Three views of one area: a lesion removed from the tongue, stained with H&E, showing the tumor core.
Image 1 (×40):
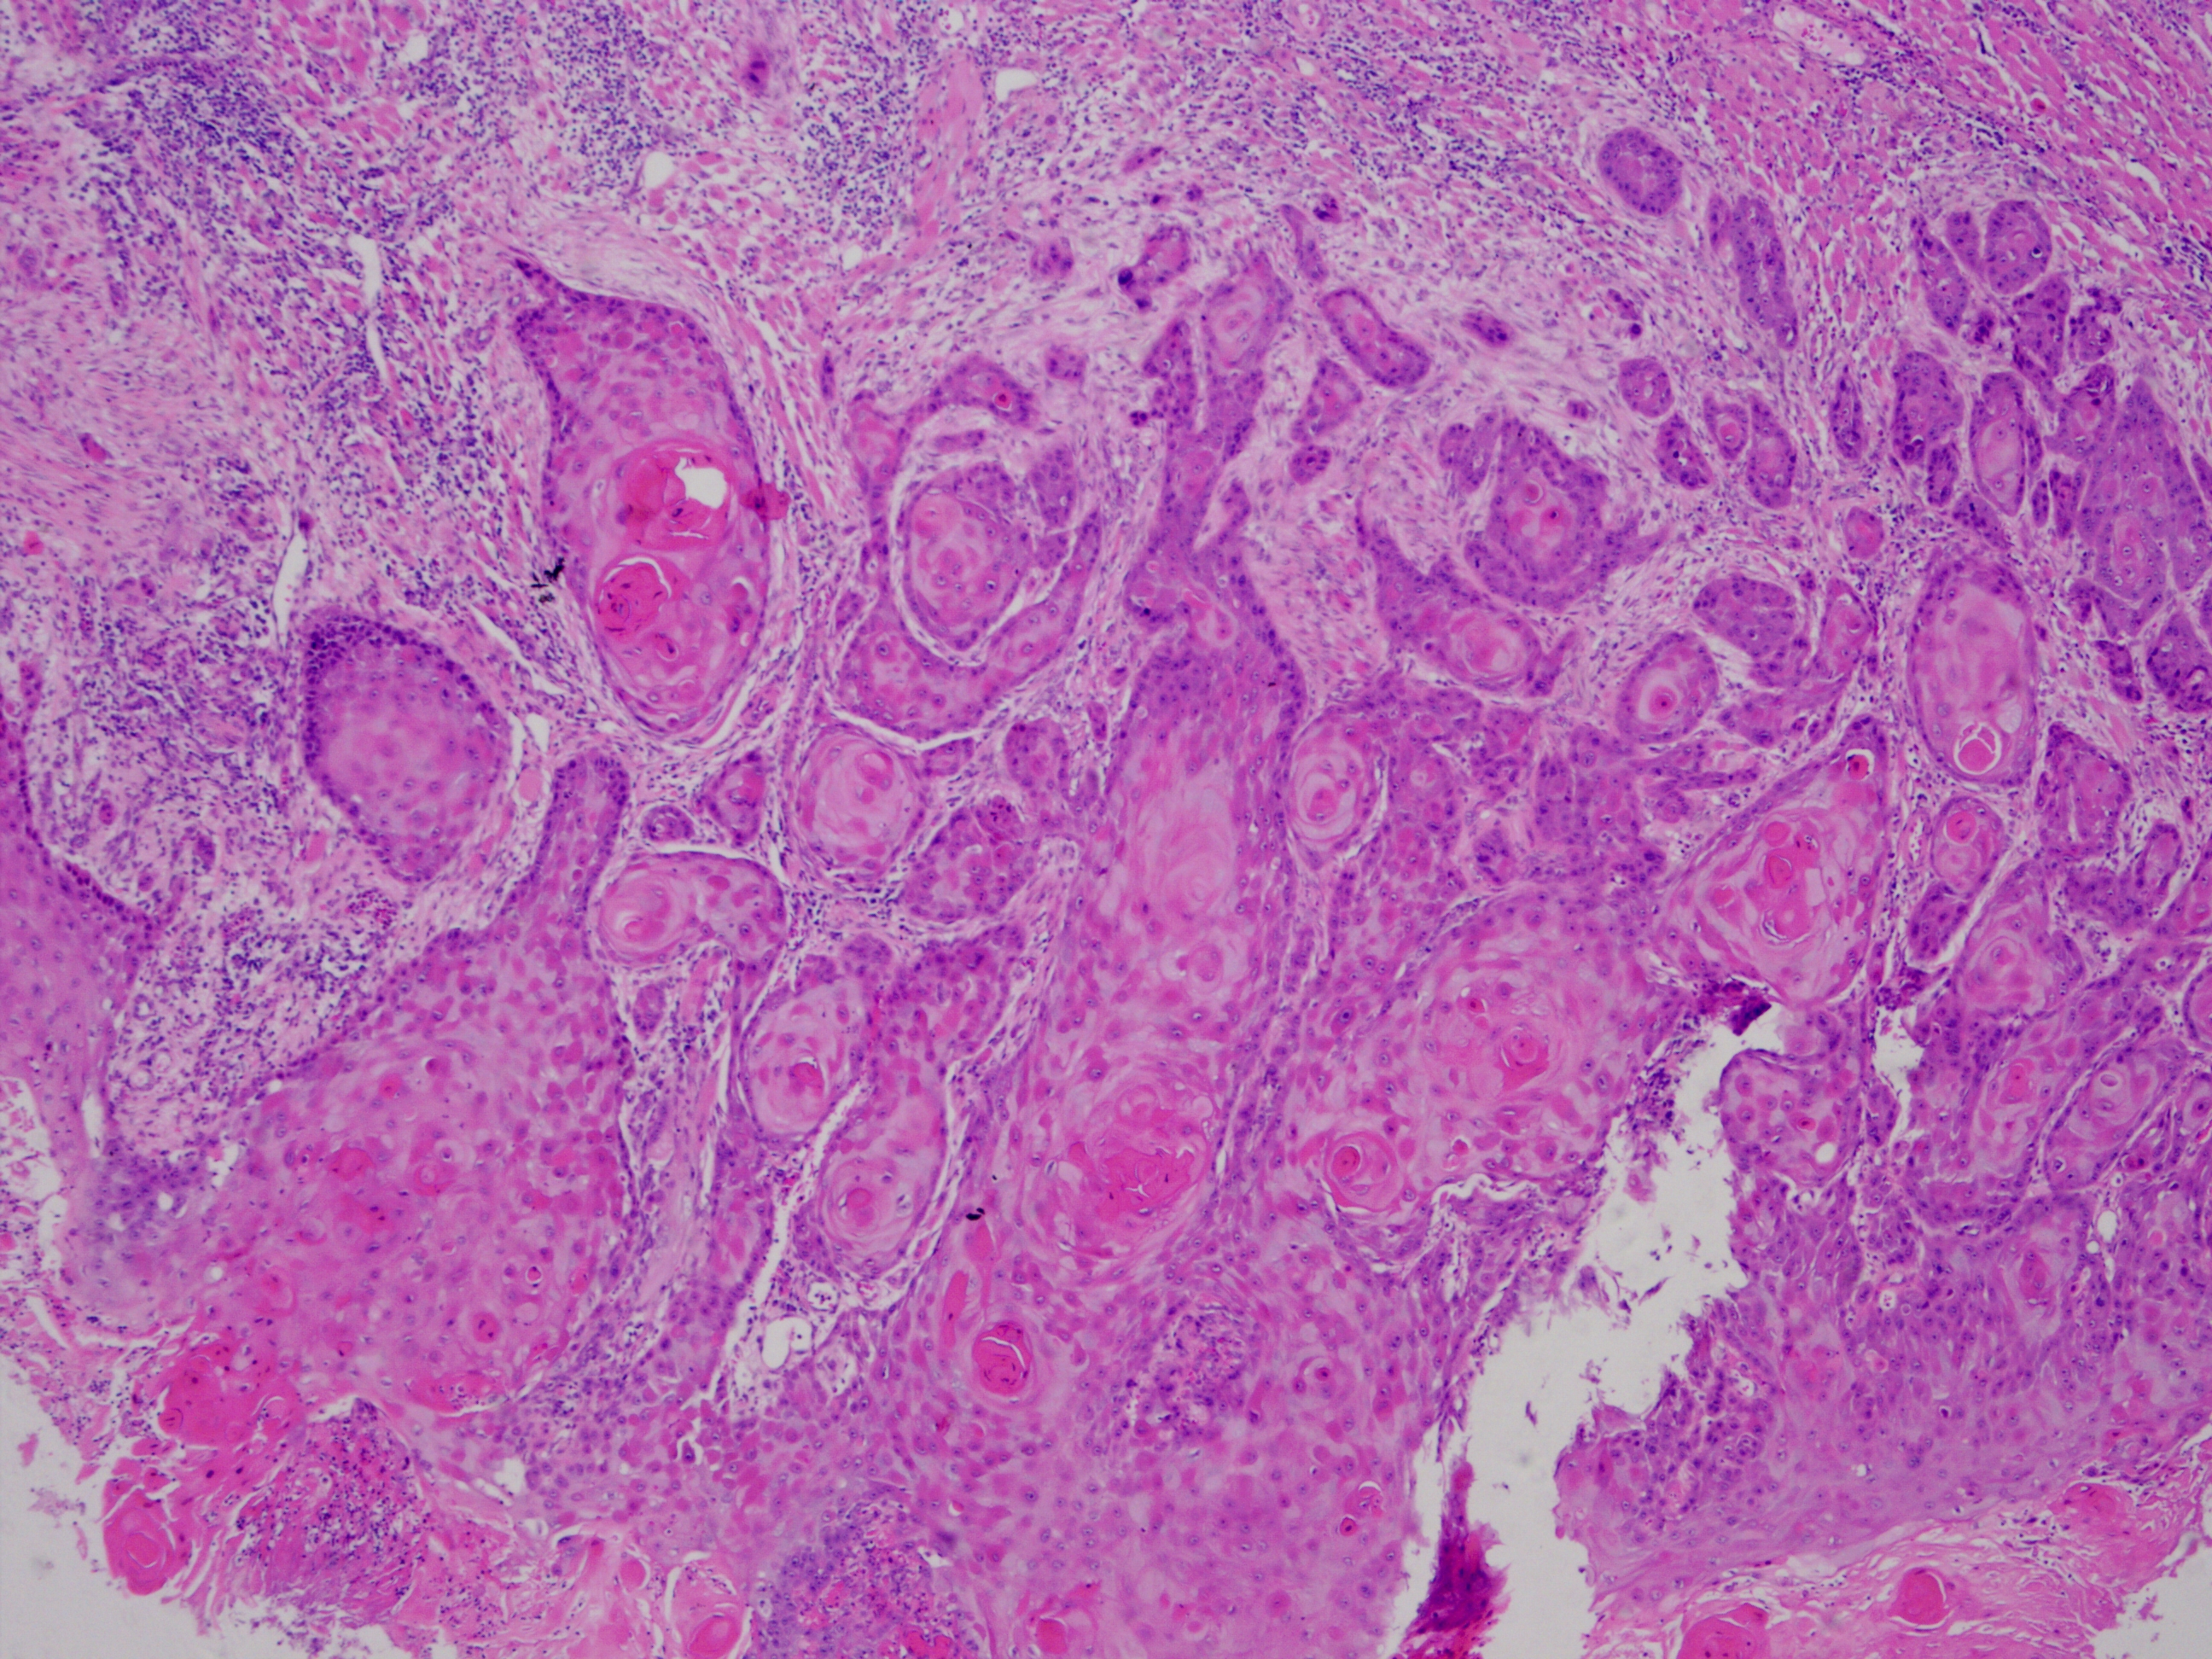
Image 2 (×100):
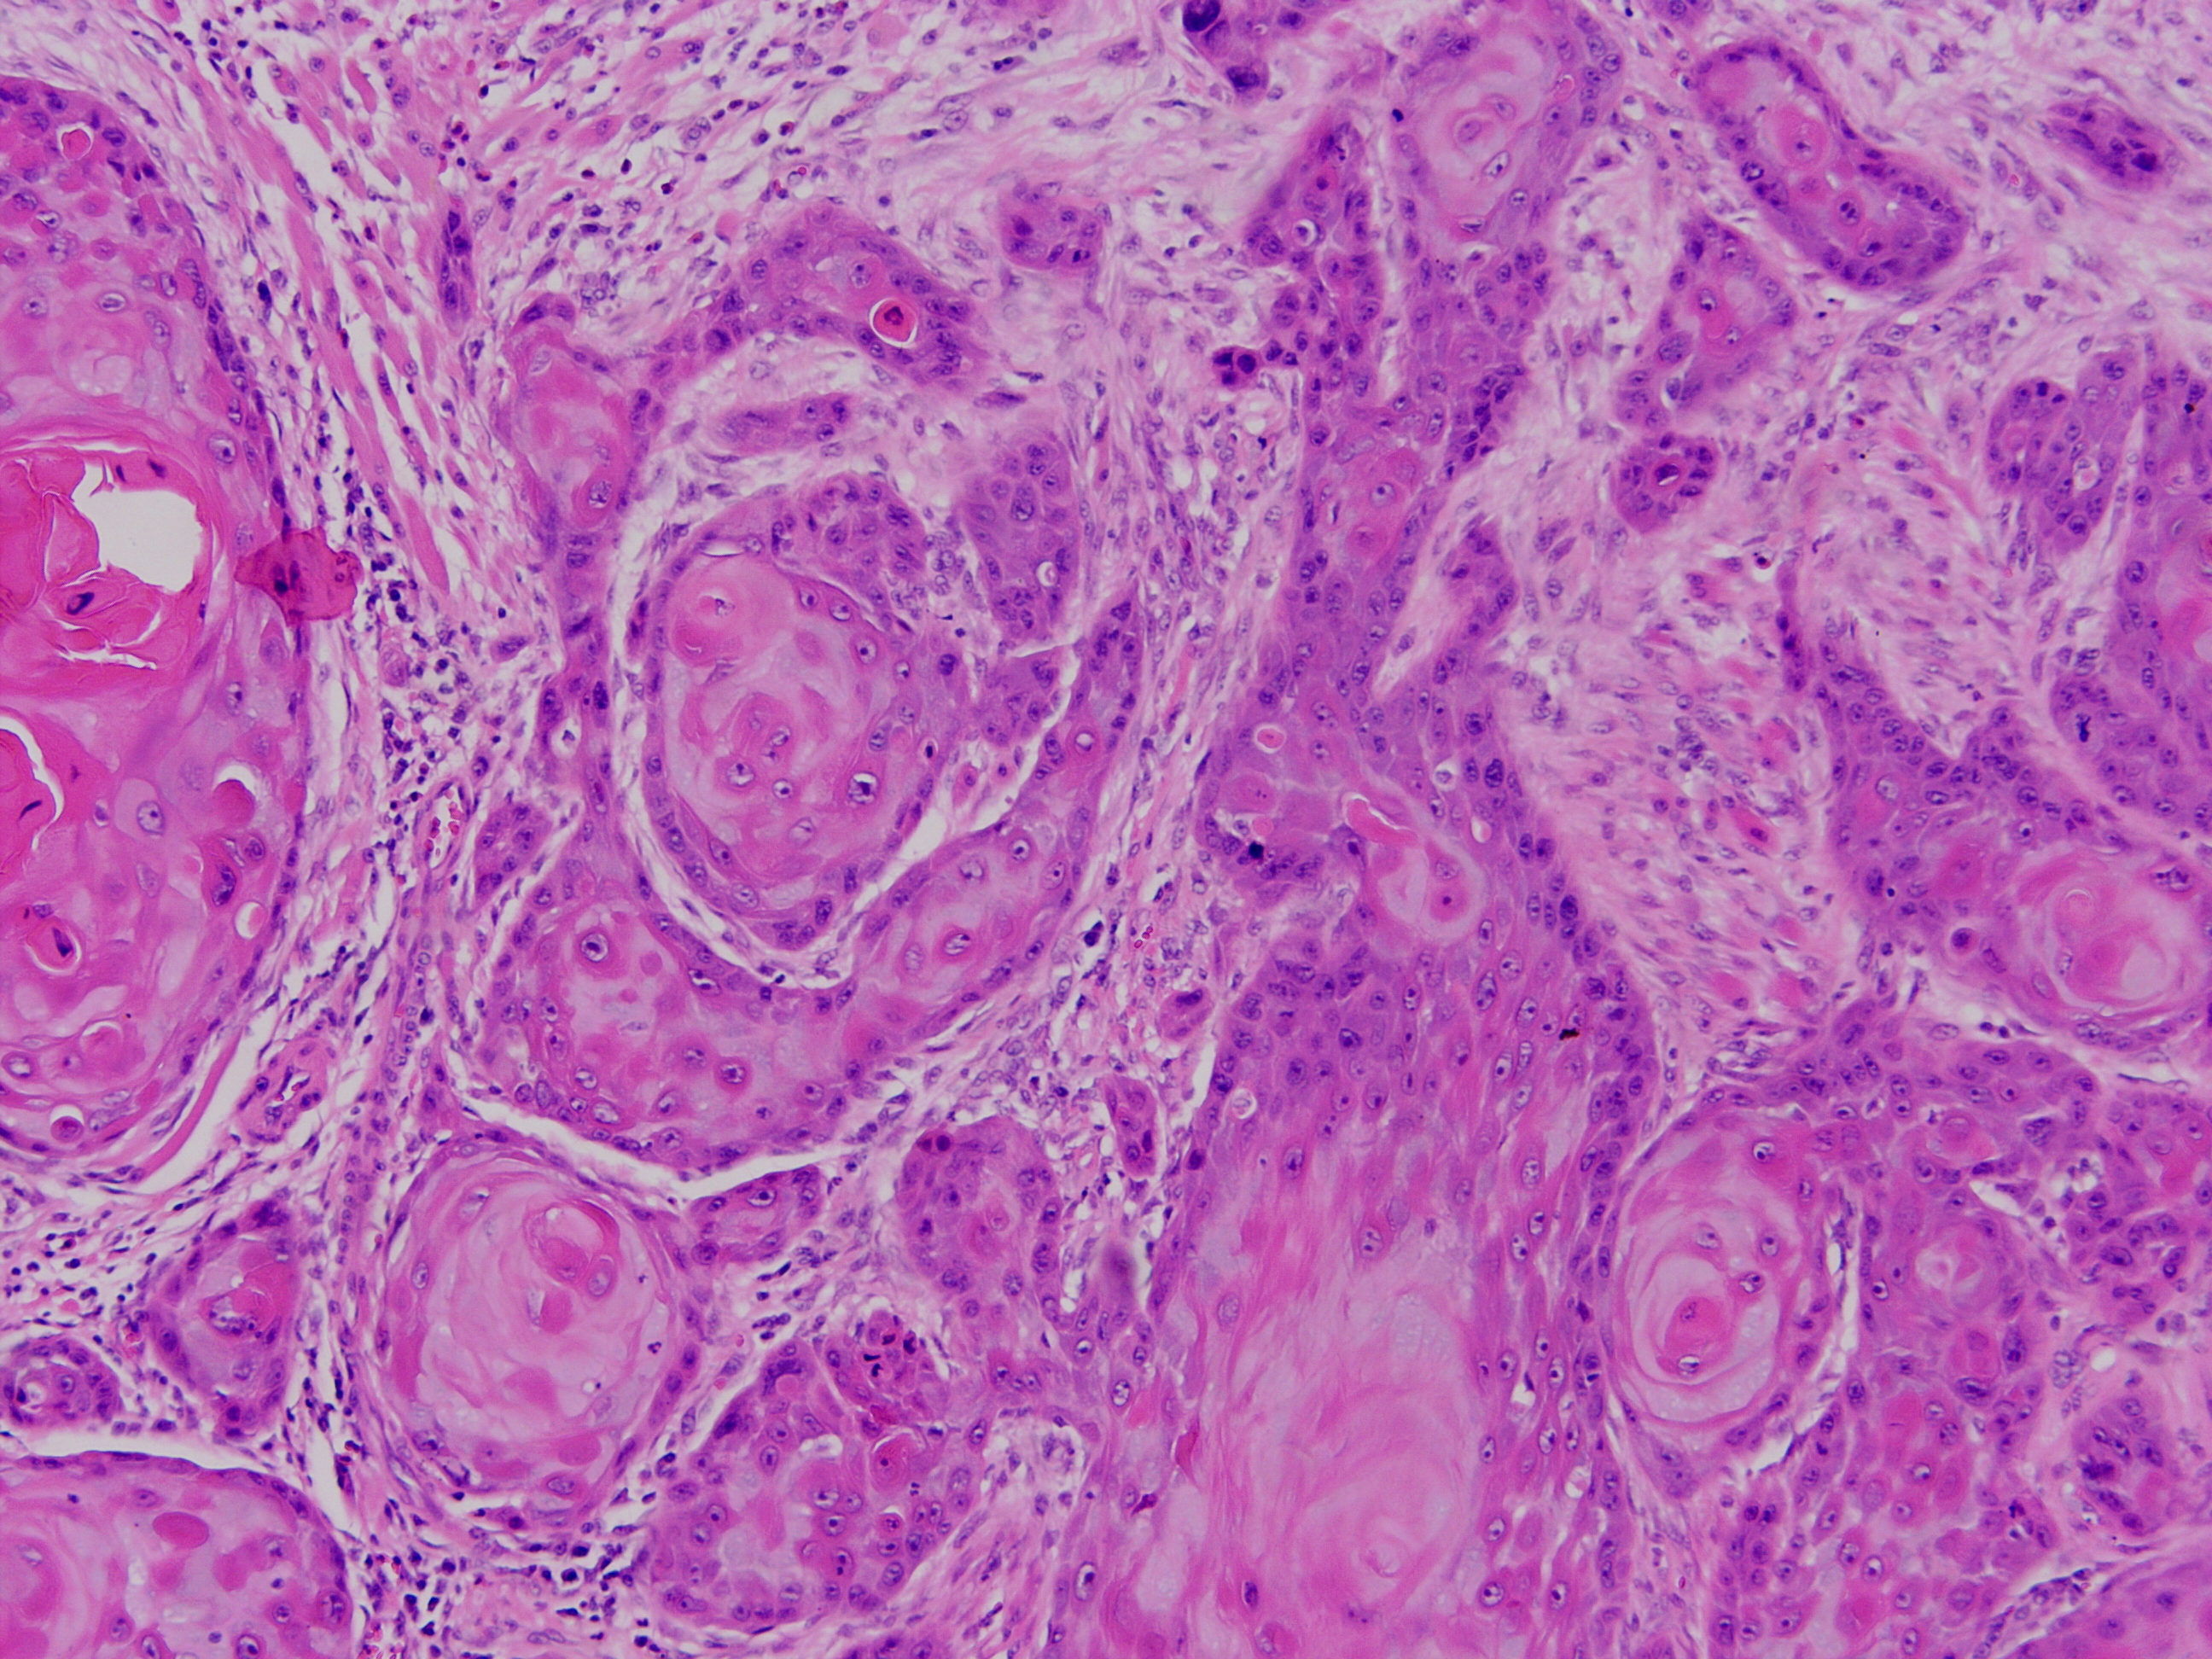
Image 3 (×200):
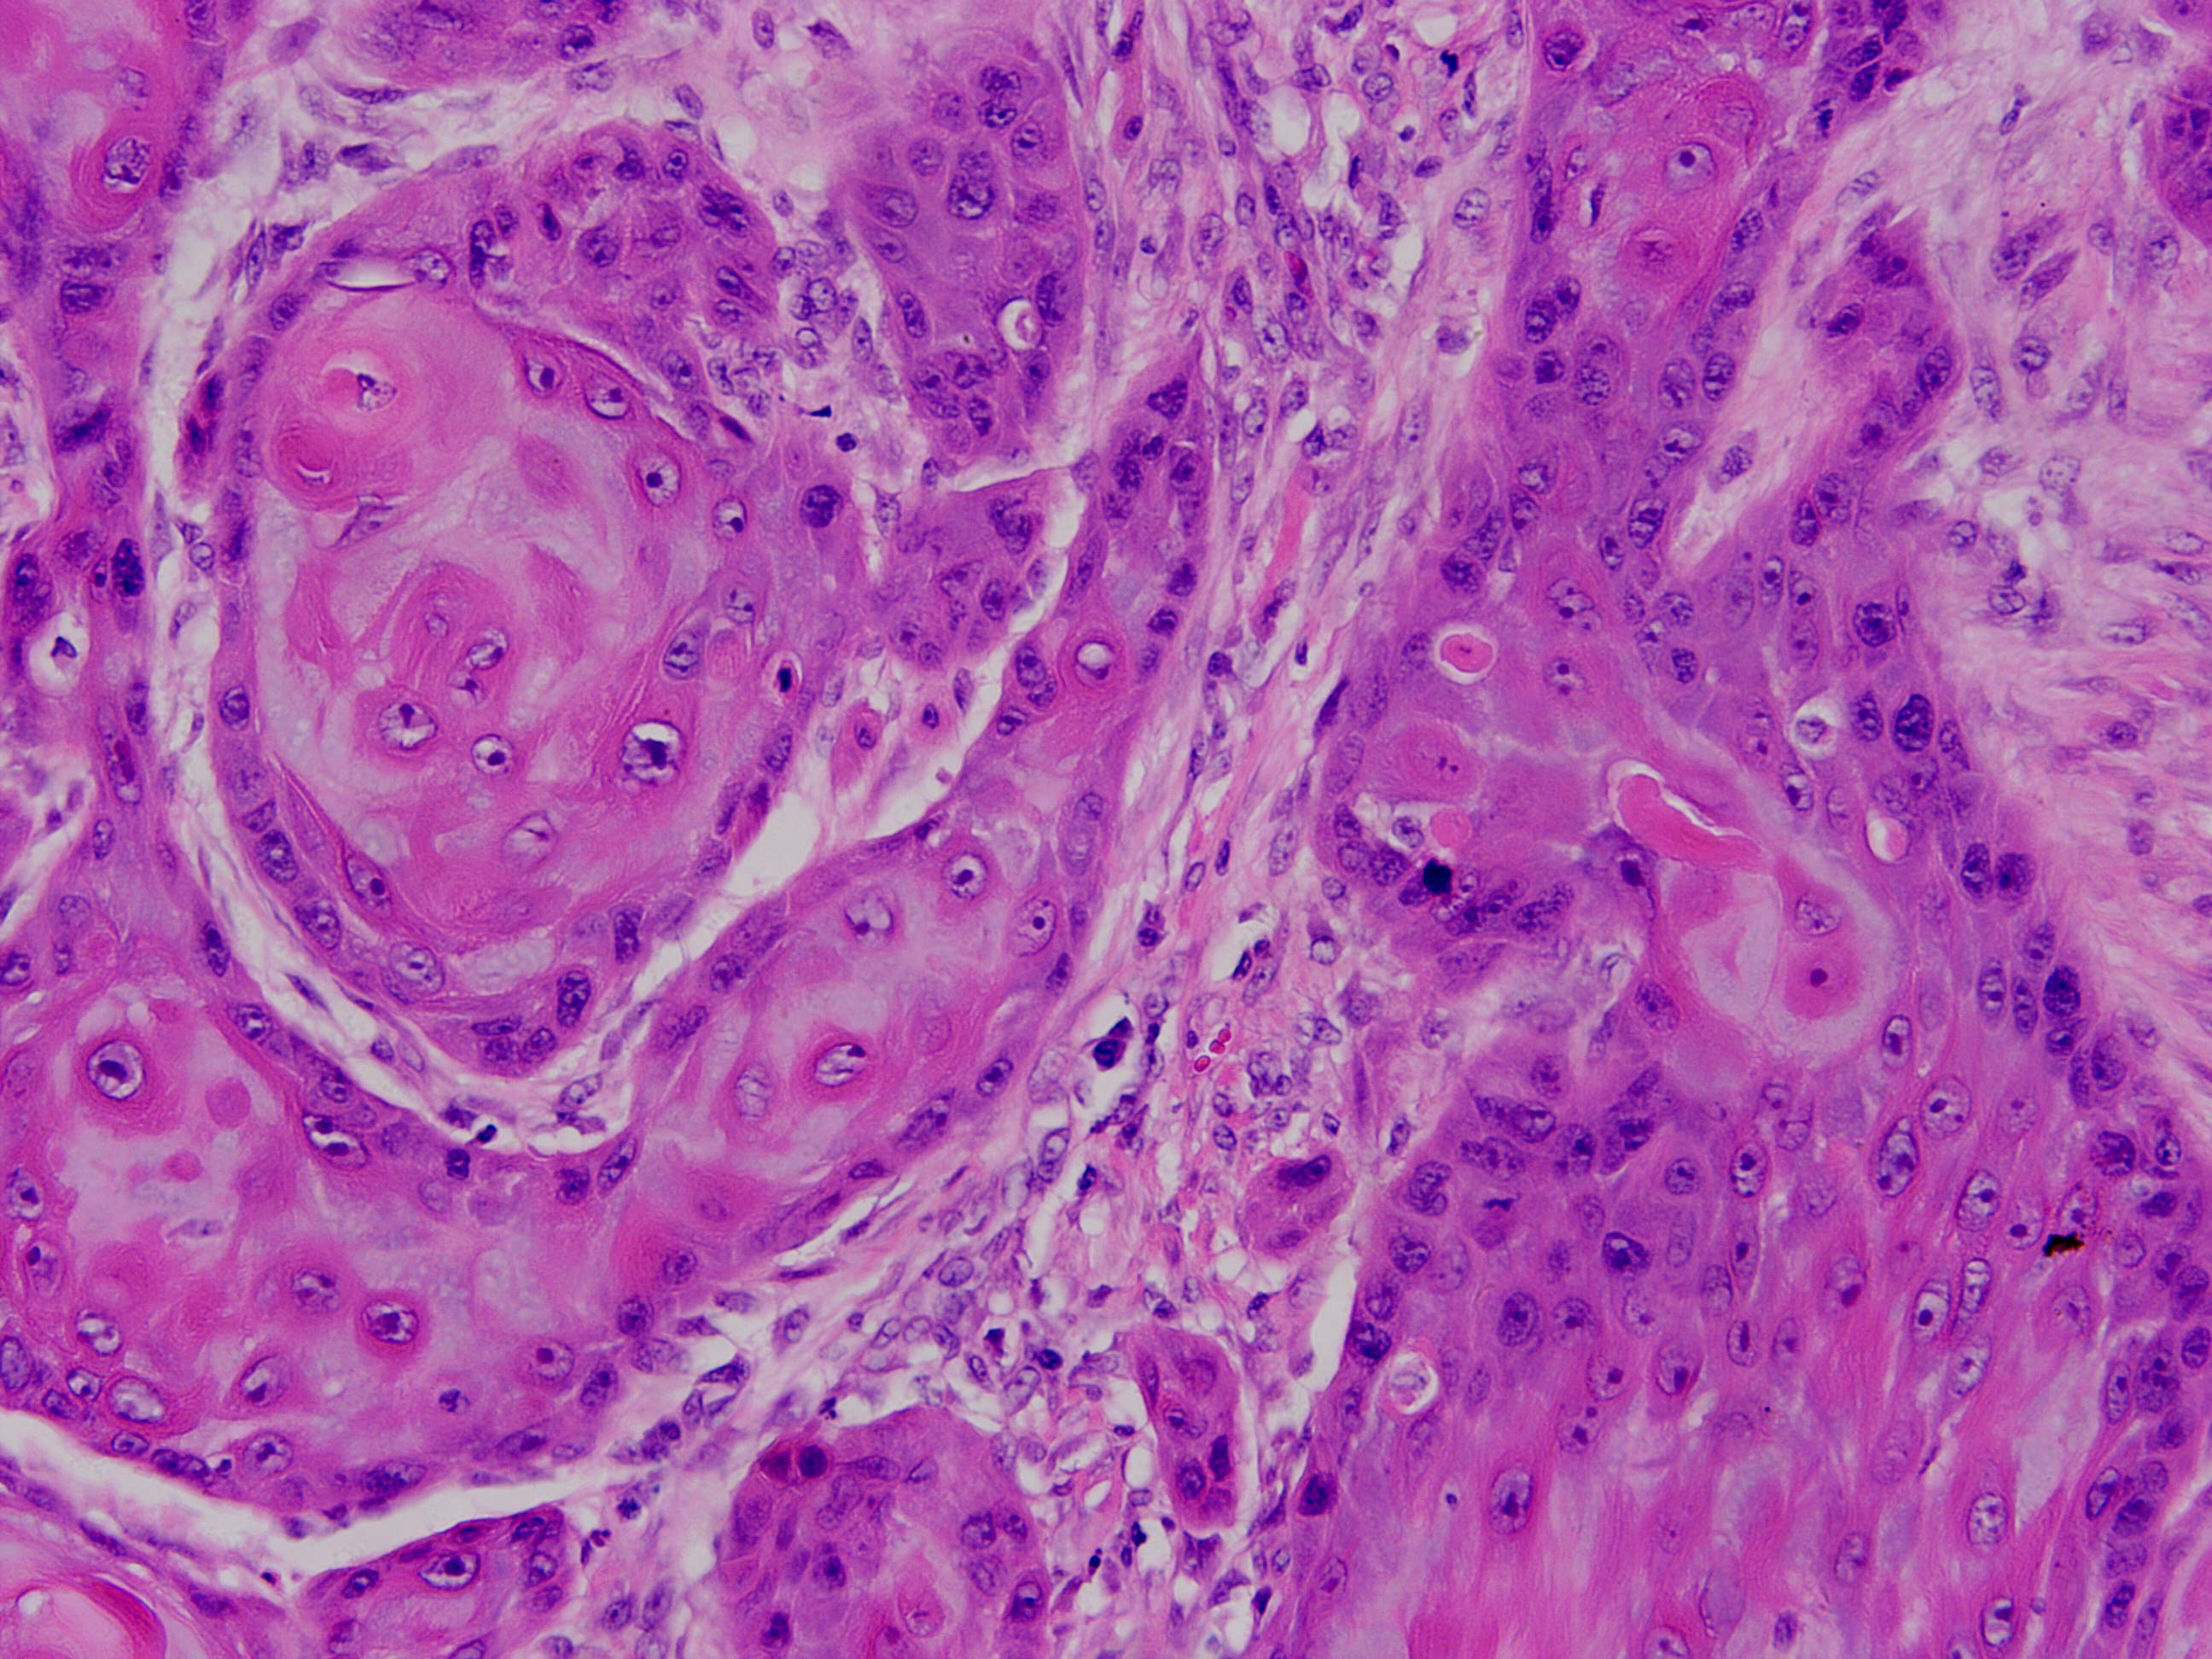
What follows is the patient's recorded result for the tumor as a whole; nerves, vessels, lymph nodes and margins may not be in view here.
The recorded diagnosis is oral squamous cell carcinoma, well differentiated. The record does not list perineural invasion, vascular invasion or lymph node metastasis. The resection margin was clear of tumor.